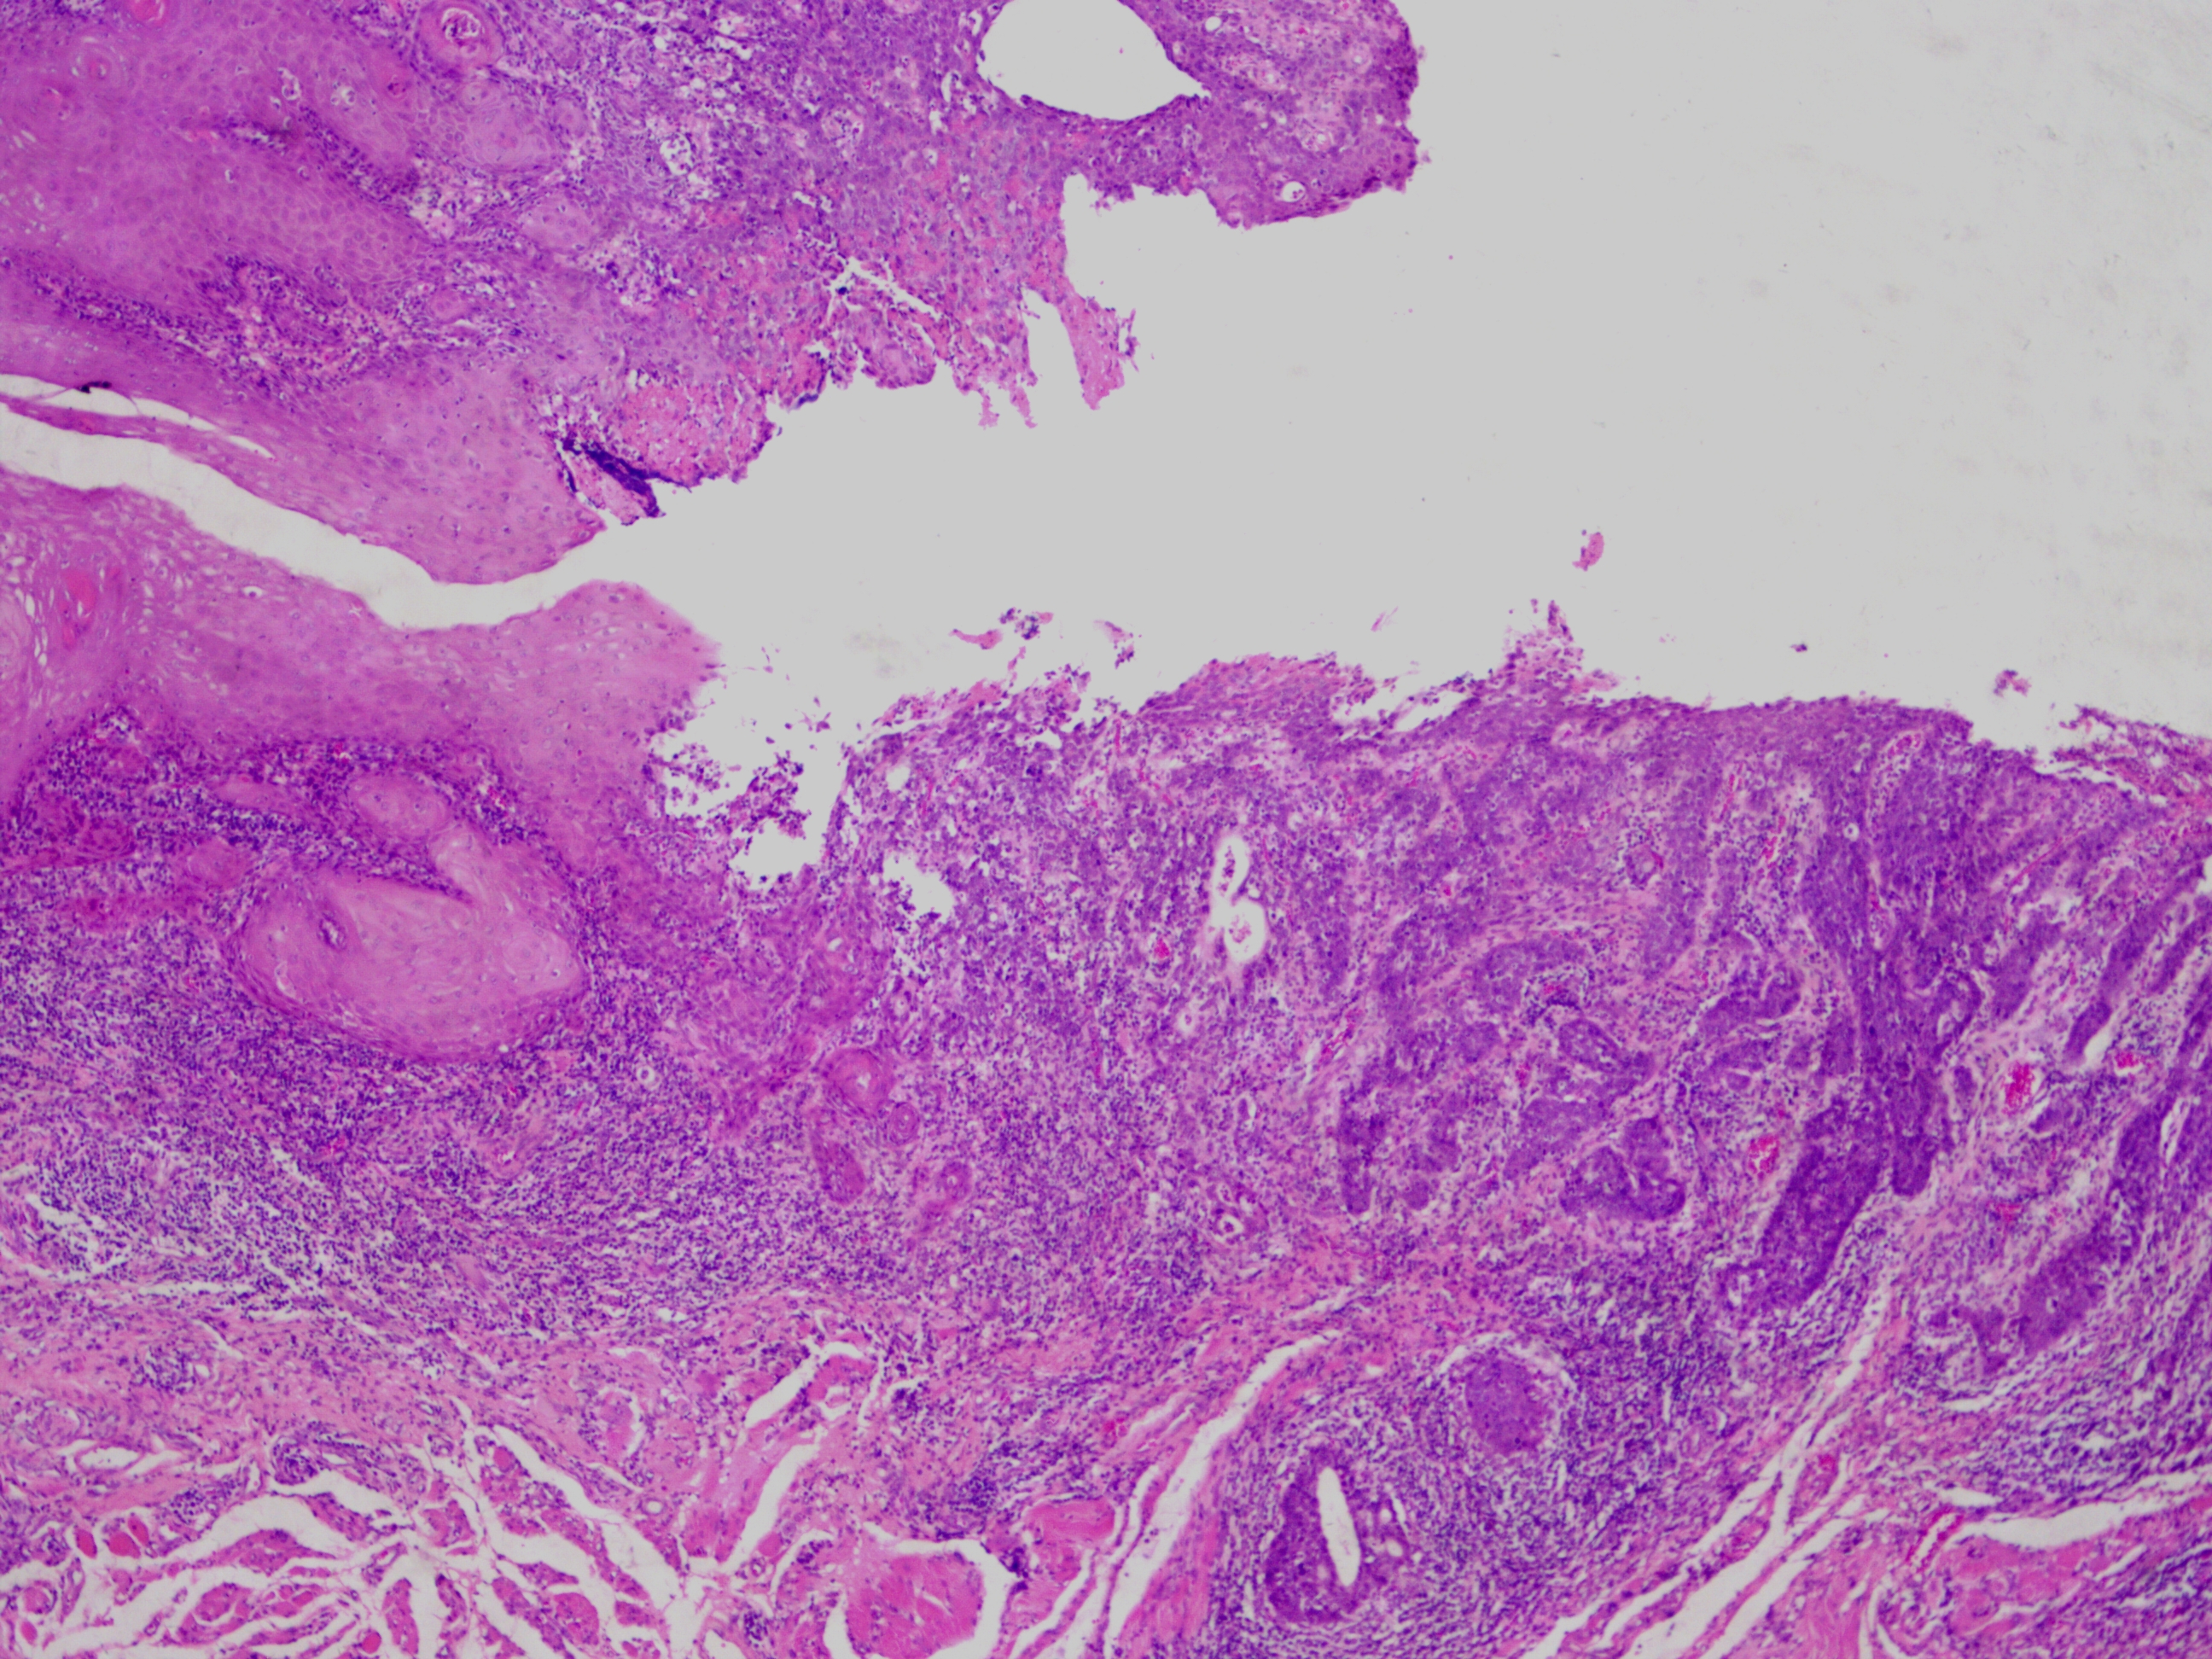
Above: original magnification x40.
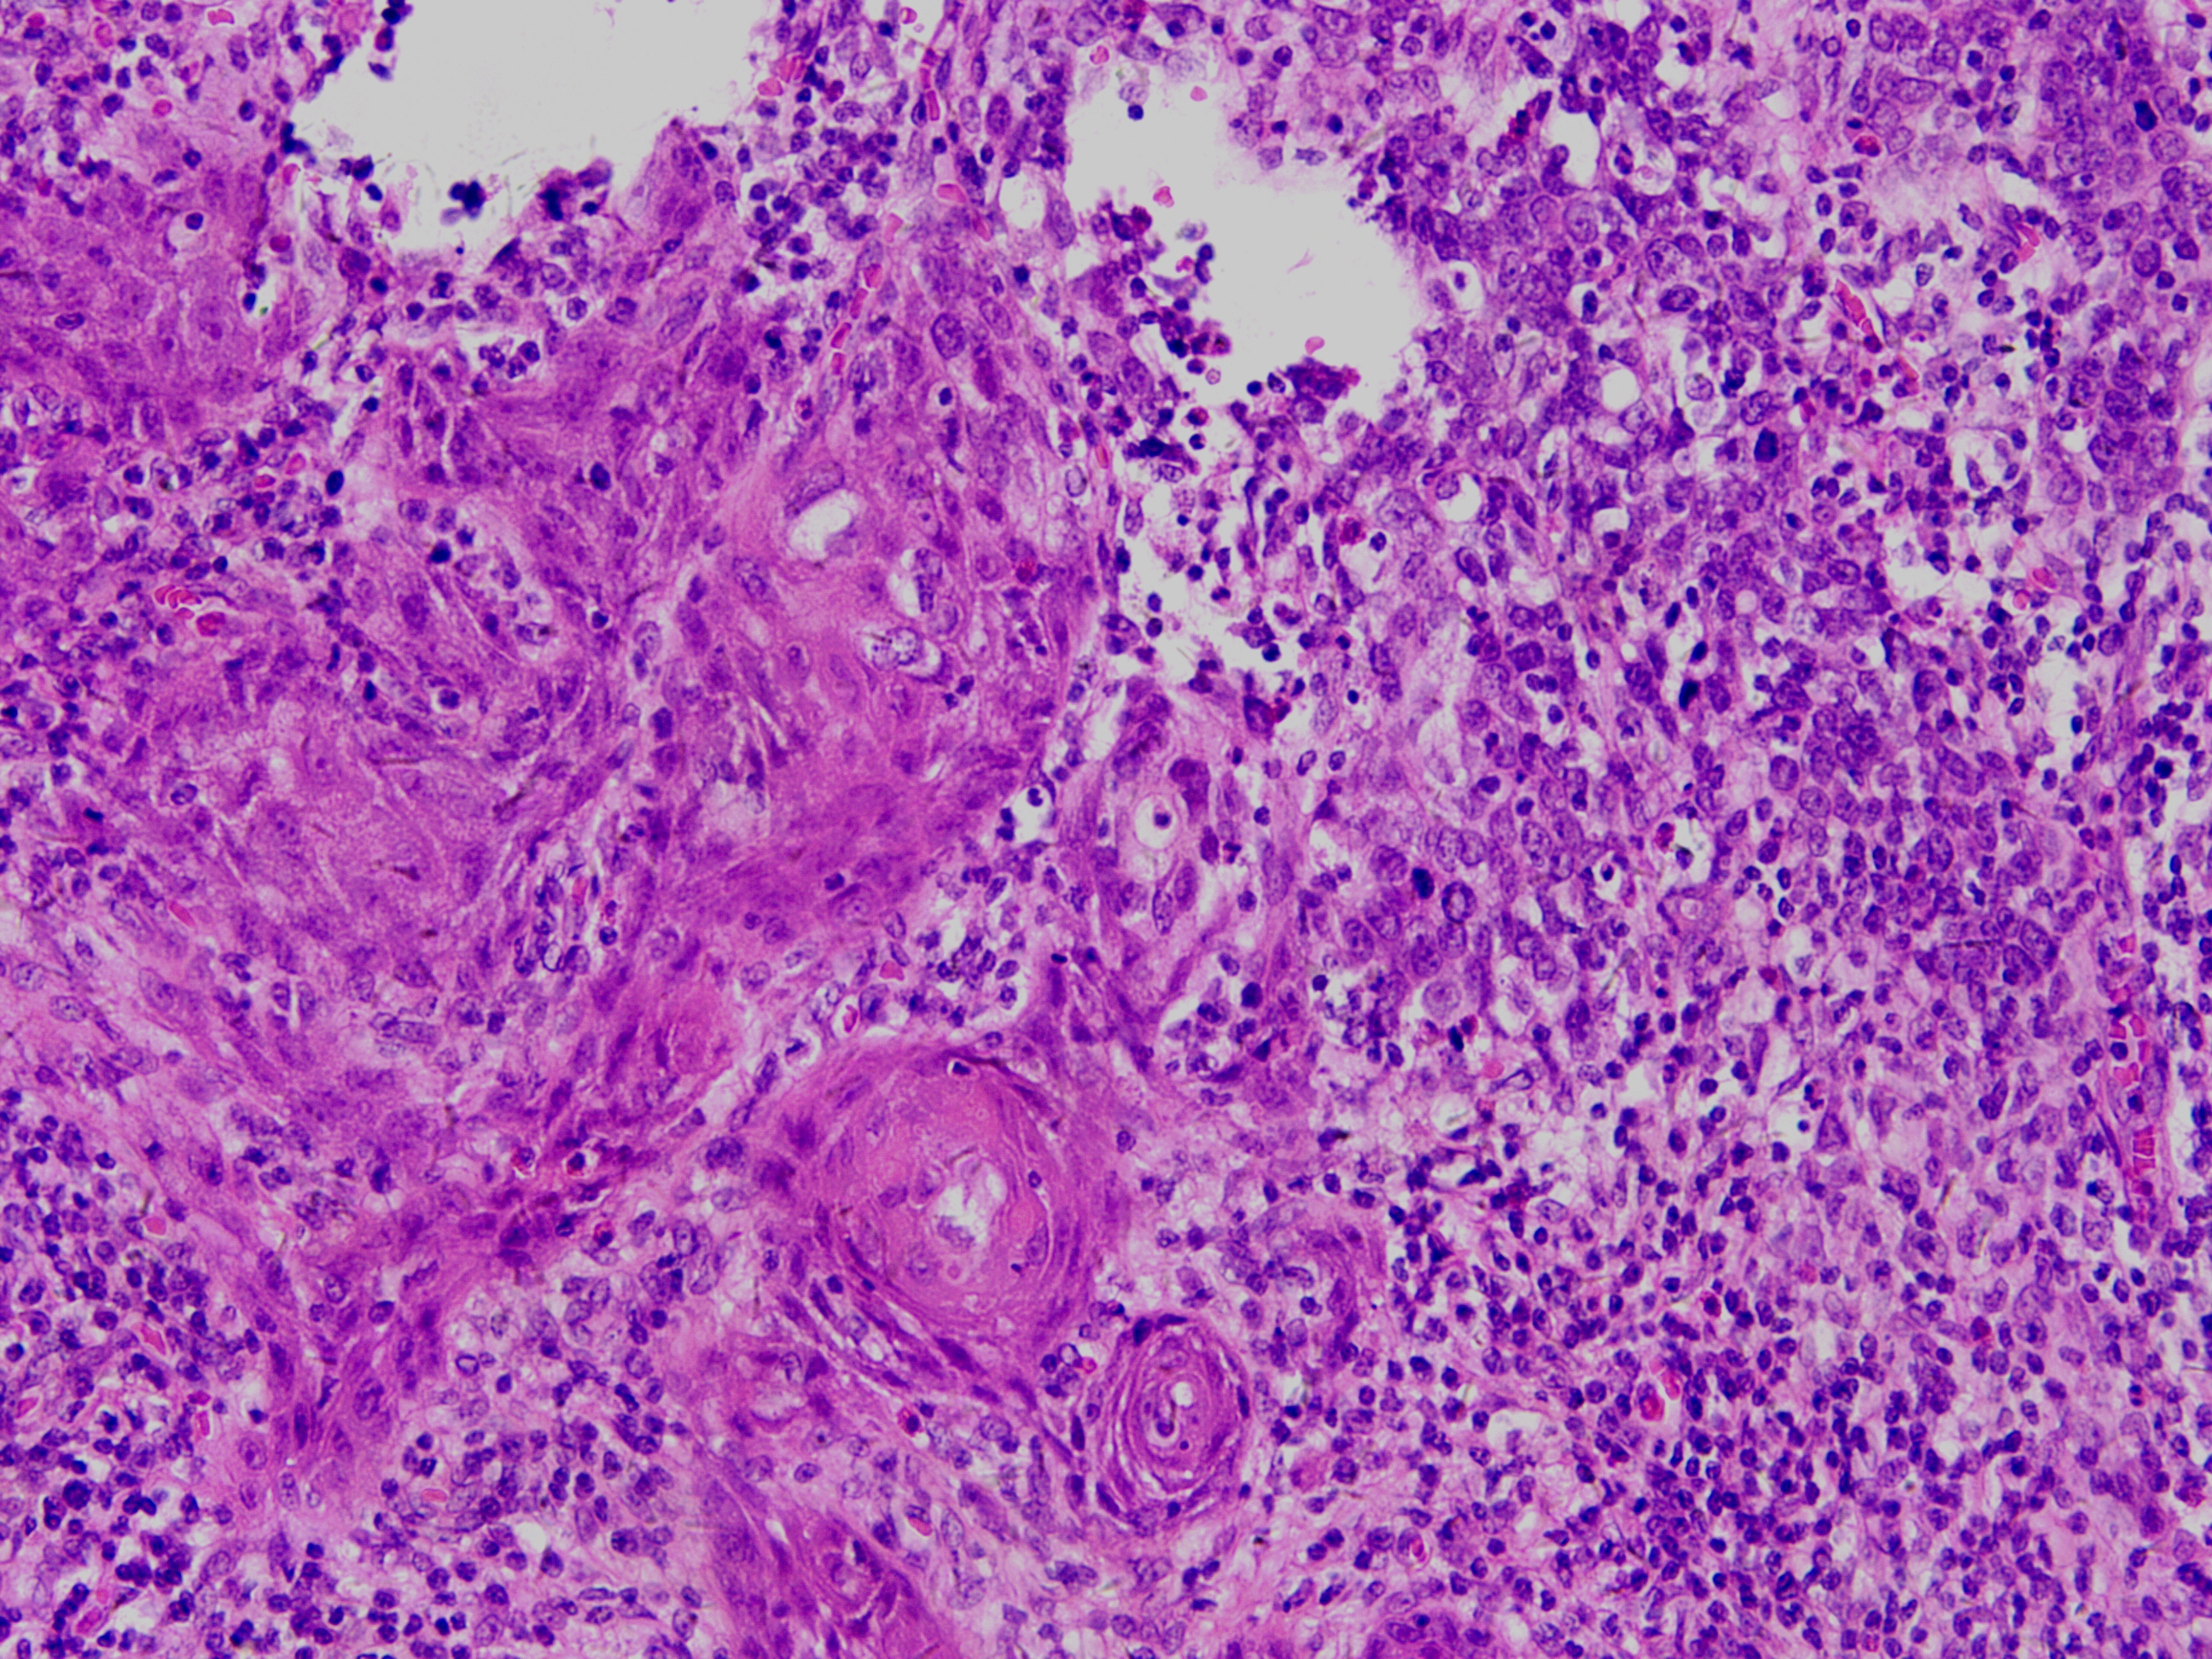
Above: original magnification x200.
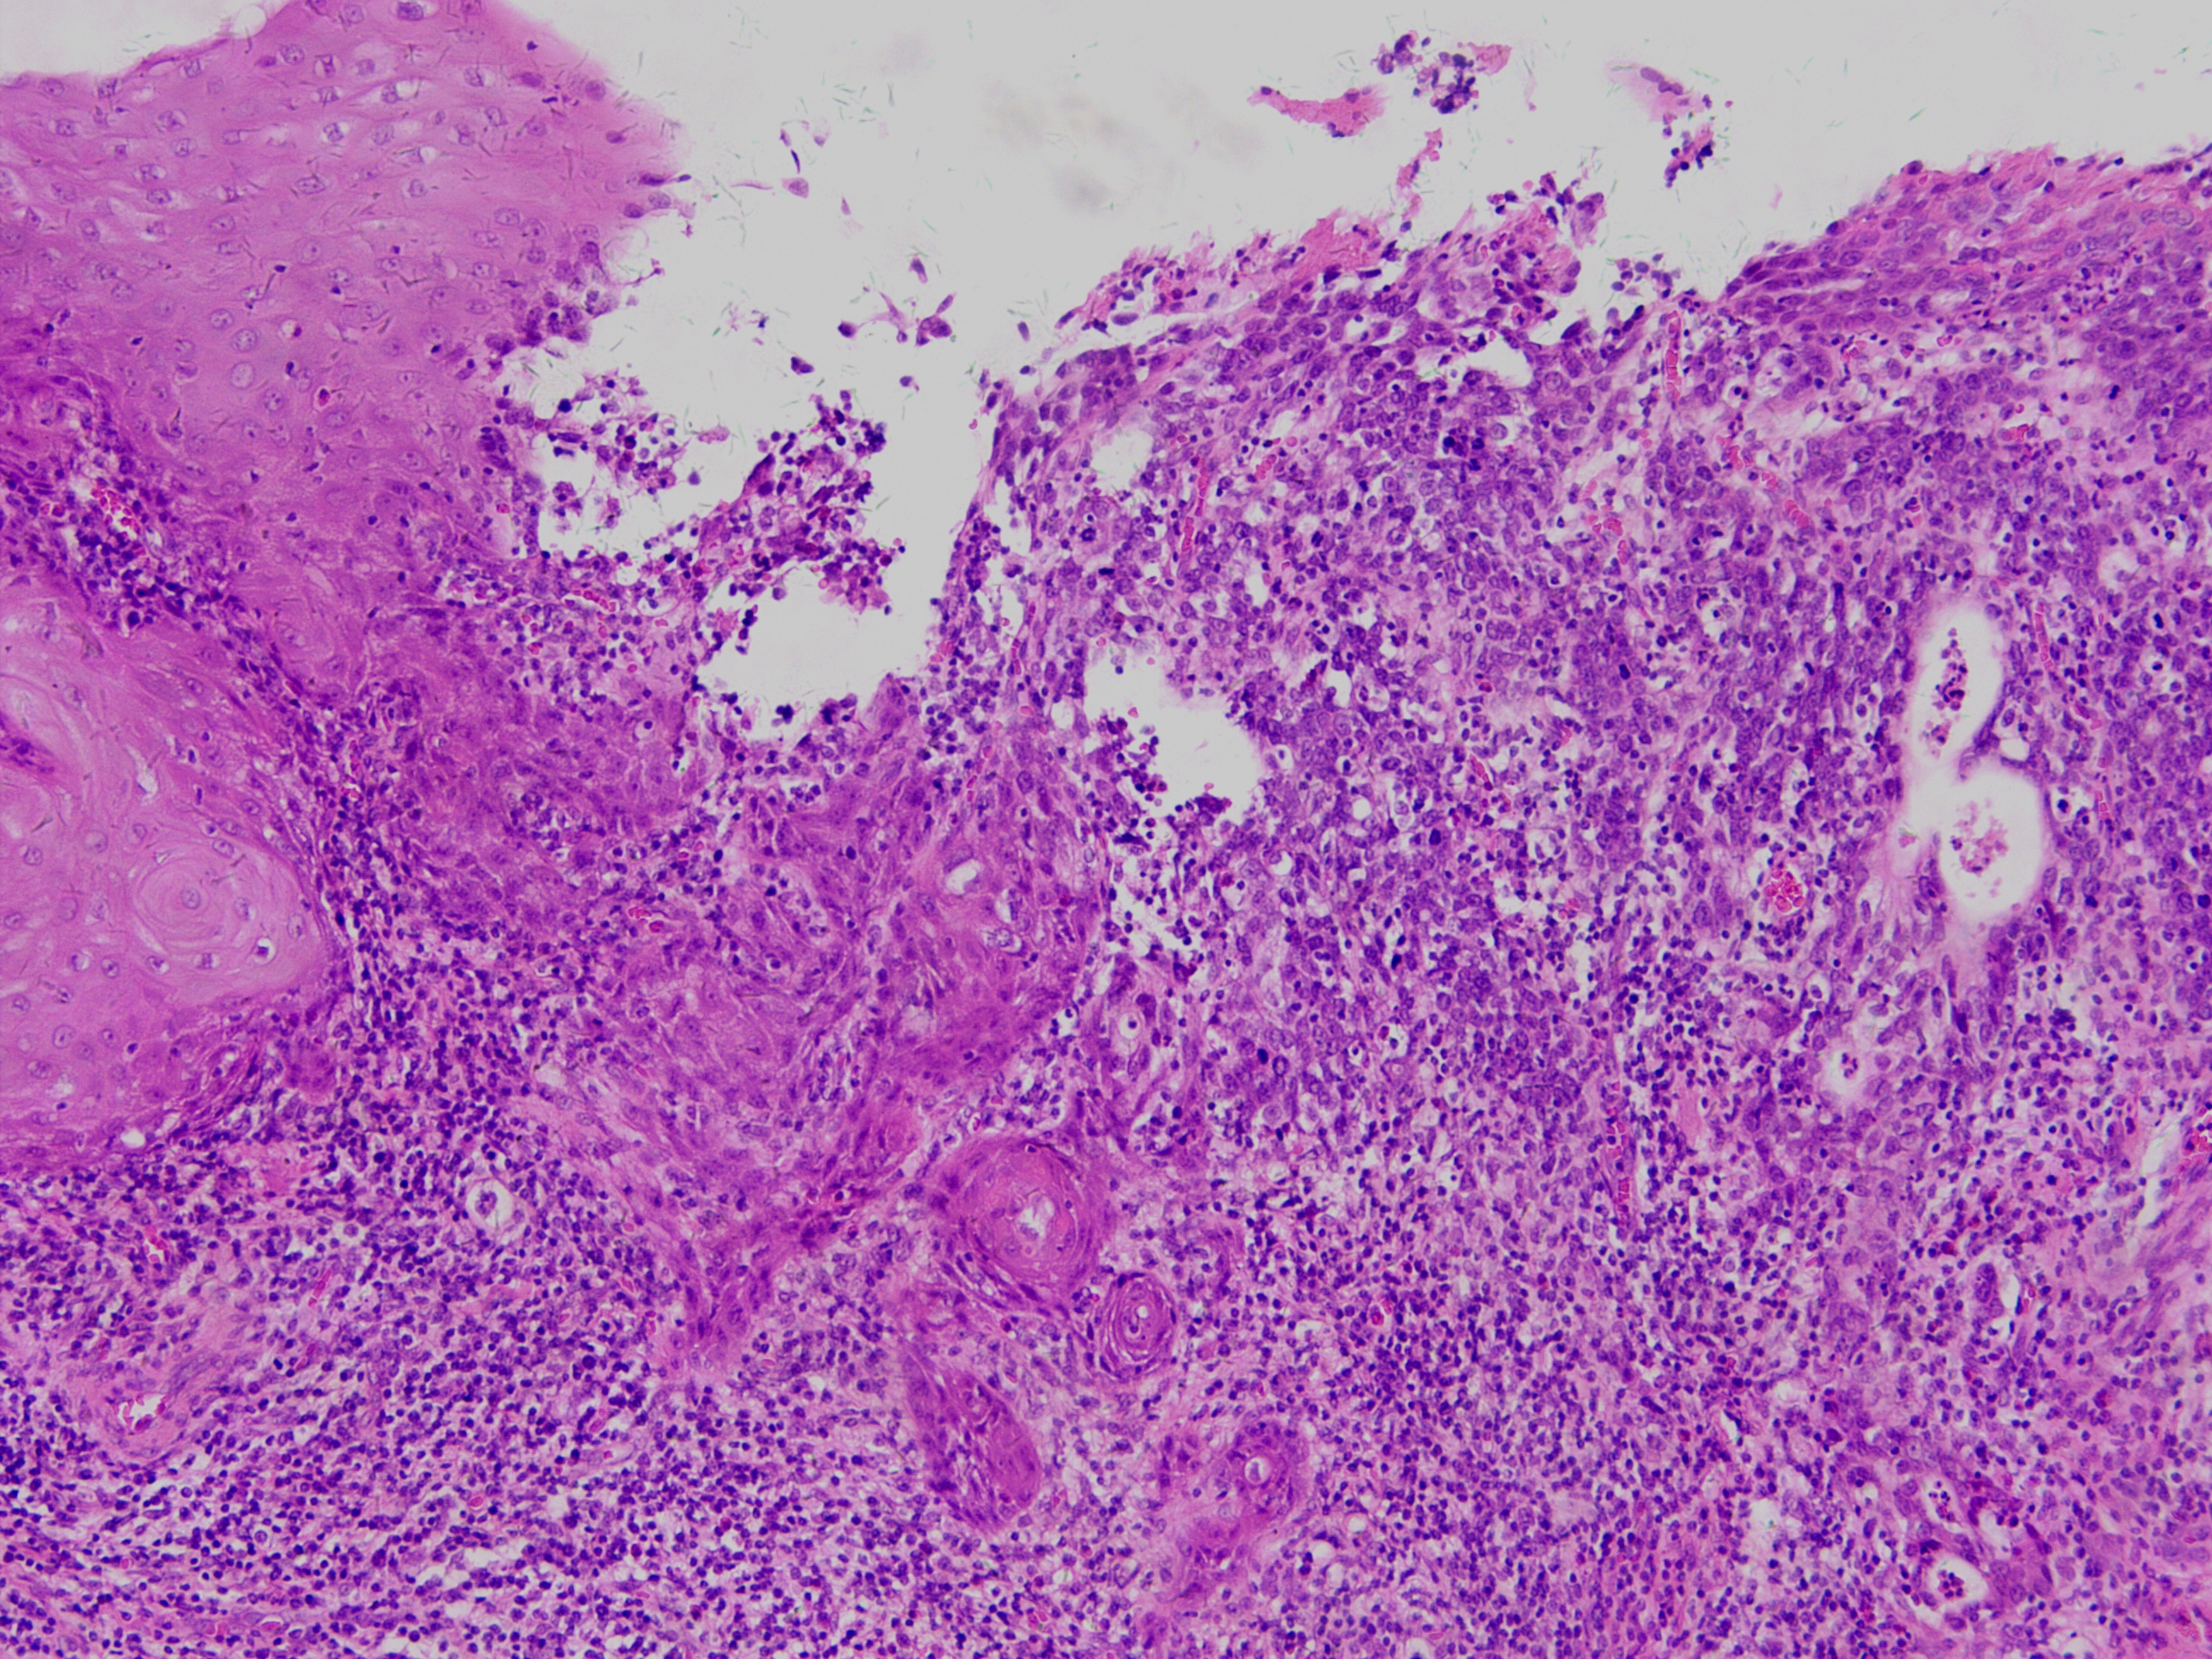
Above: original magnification x100.
Paraffin section from the tongue, H&E: three views of one area from the lesion.
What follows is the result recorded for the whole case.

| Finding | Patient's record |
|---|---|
| Diagnosis | oral squamous cell carcinoma |
| Histologic grade | poorly differentiated |